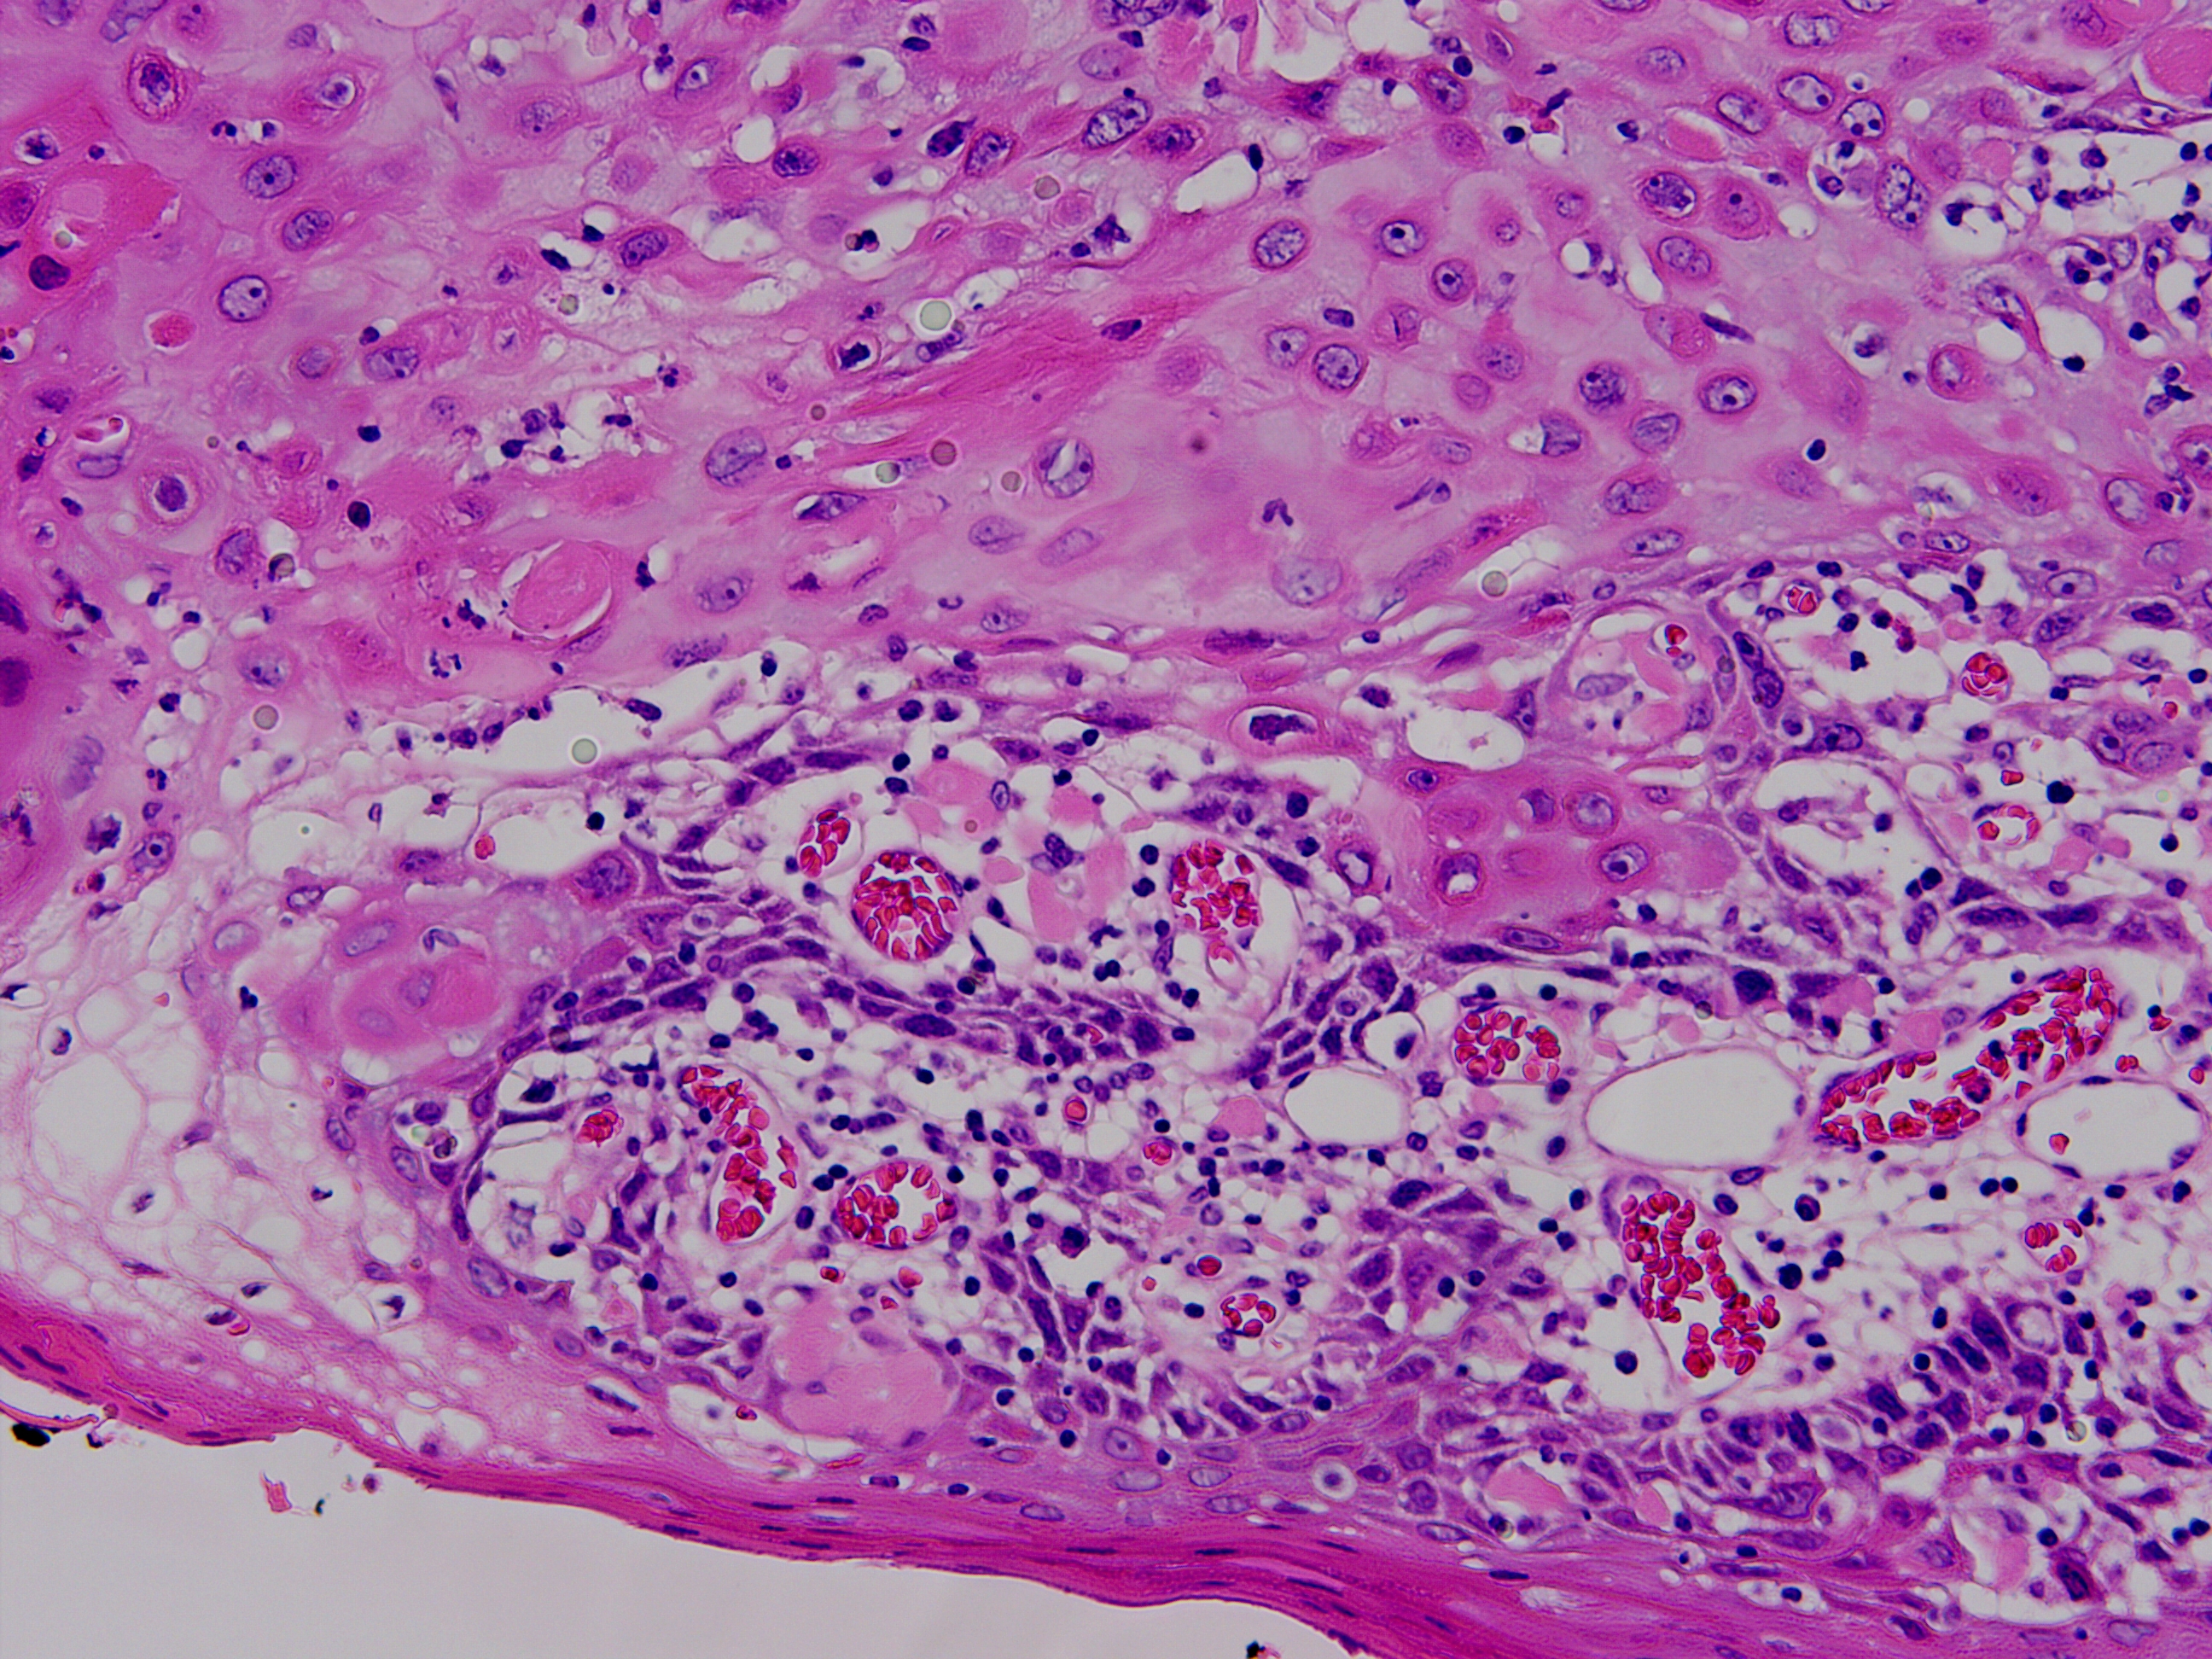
View 1: original magnification x200.
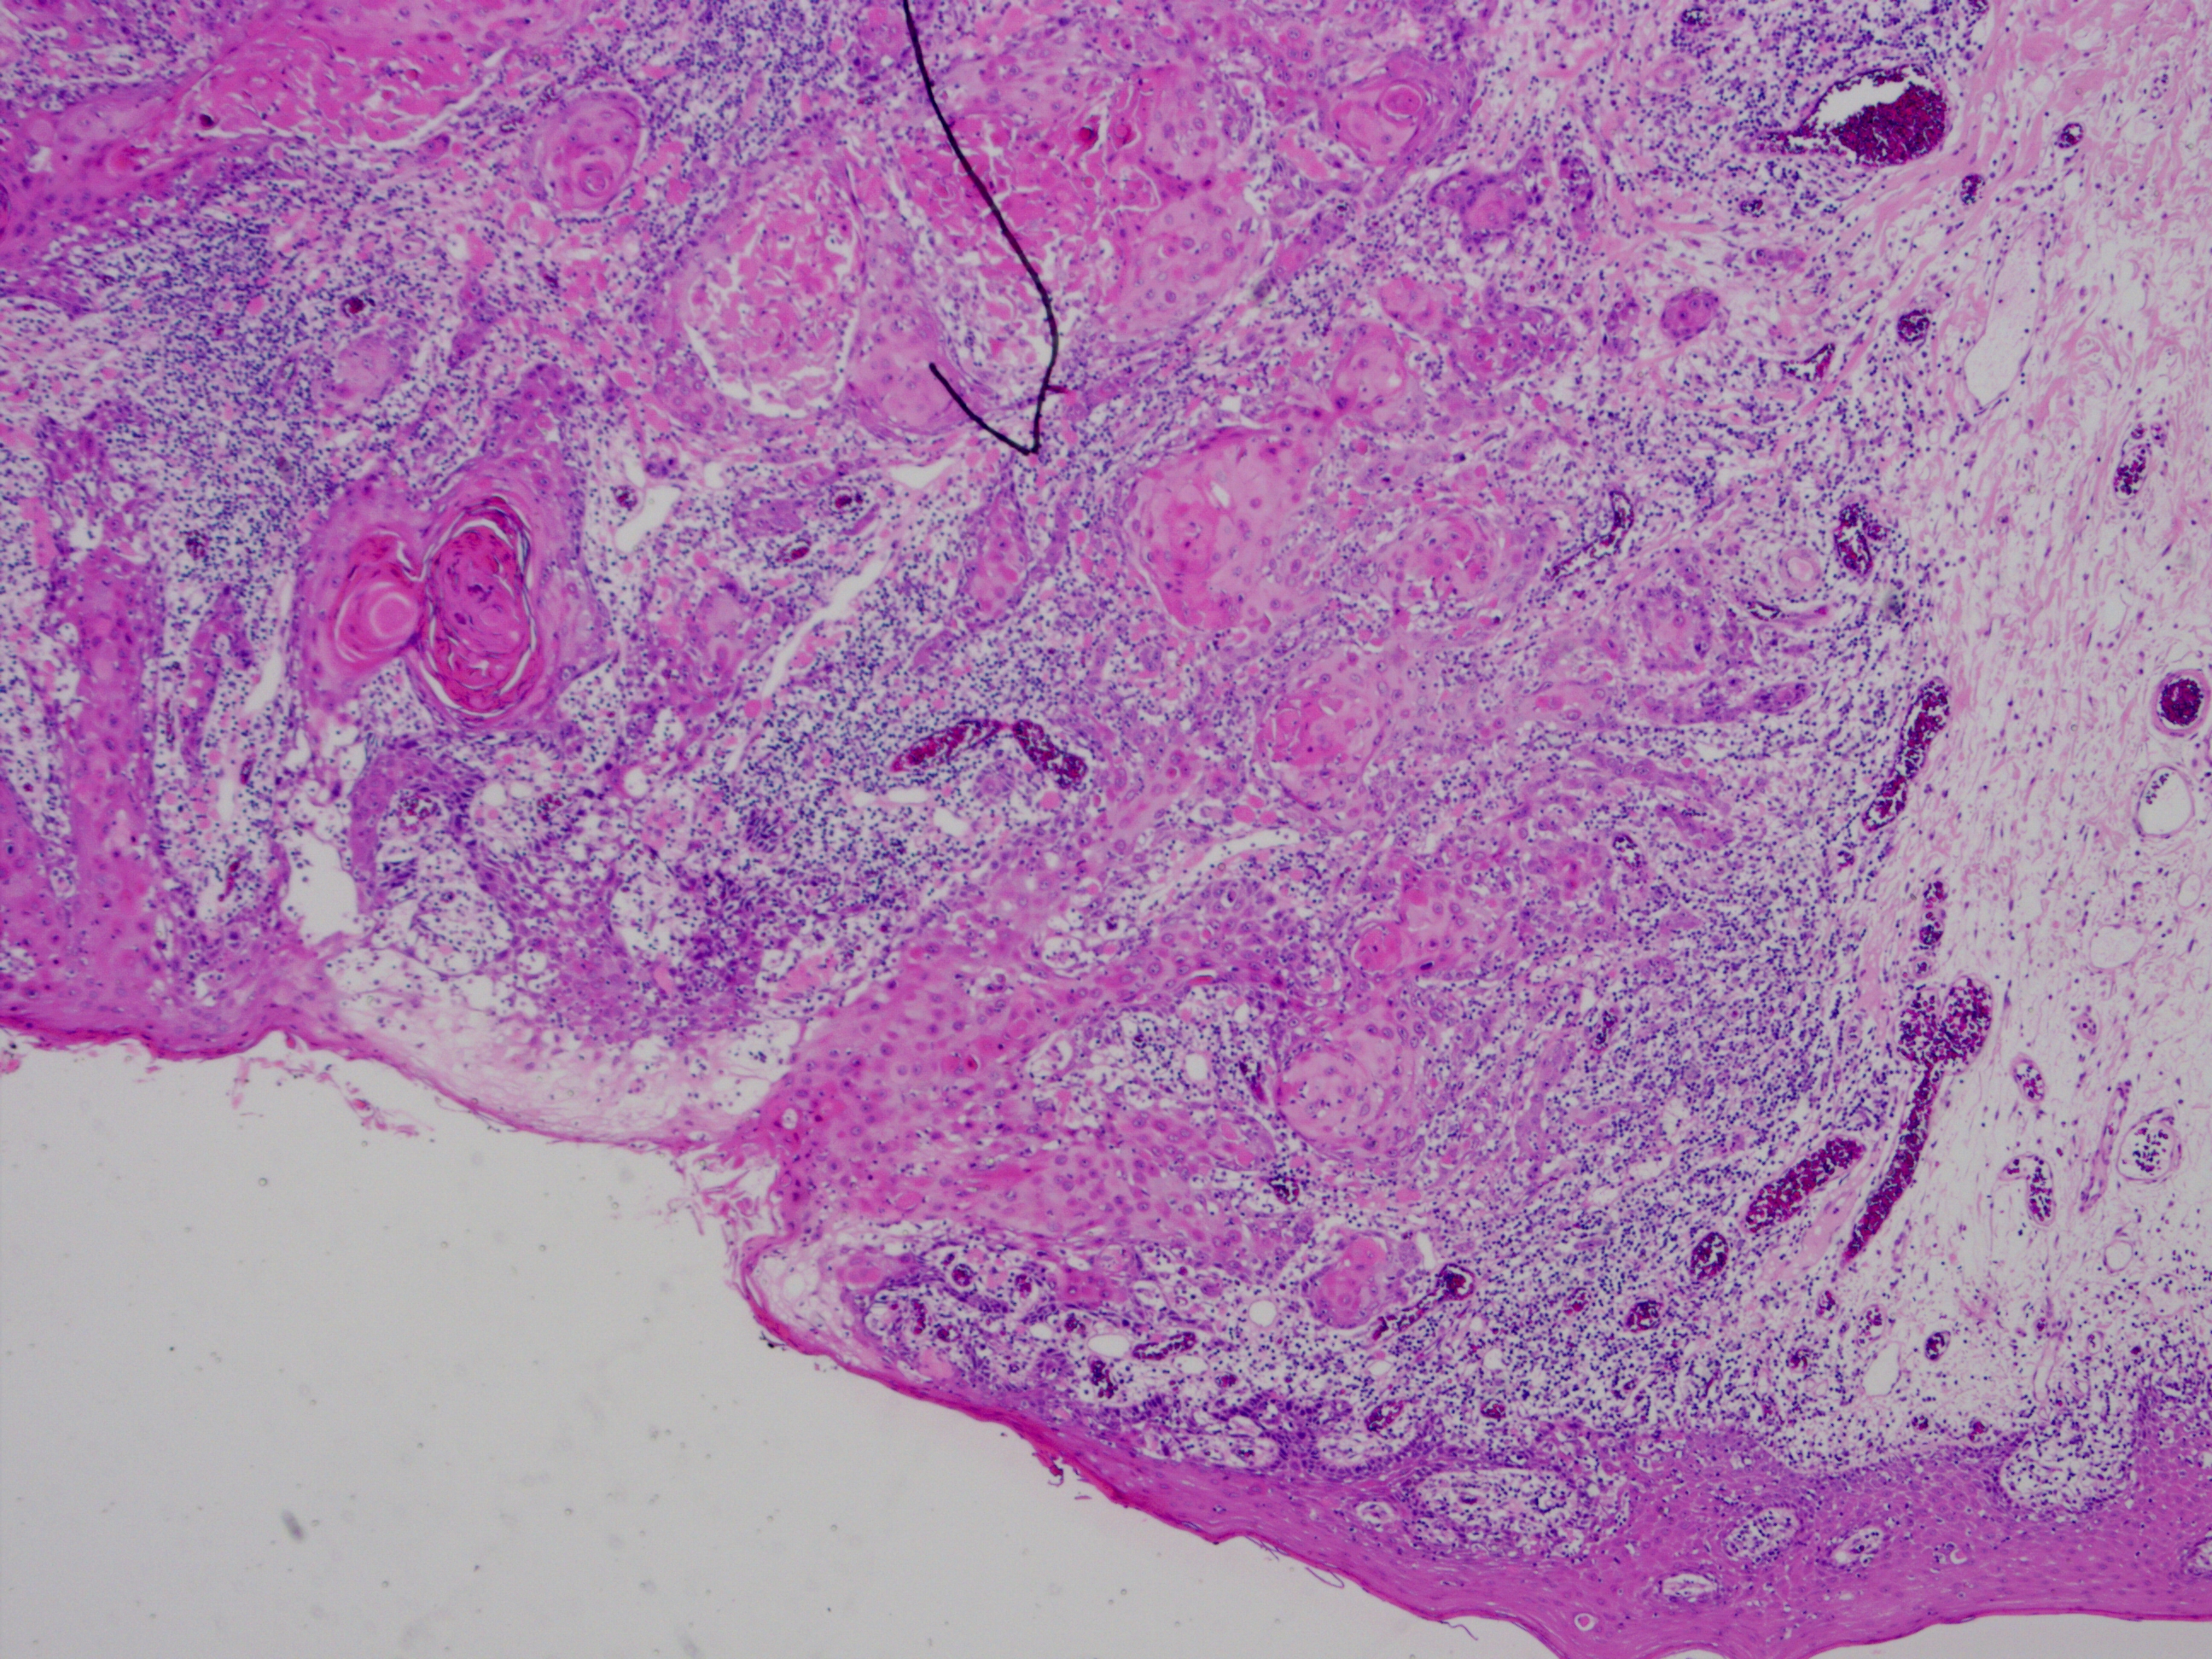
View 2: original magnification x40.
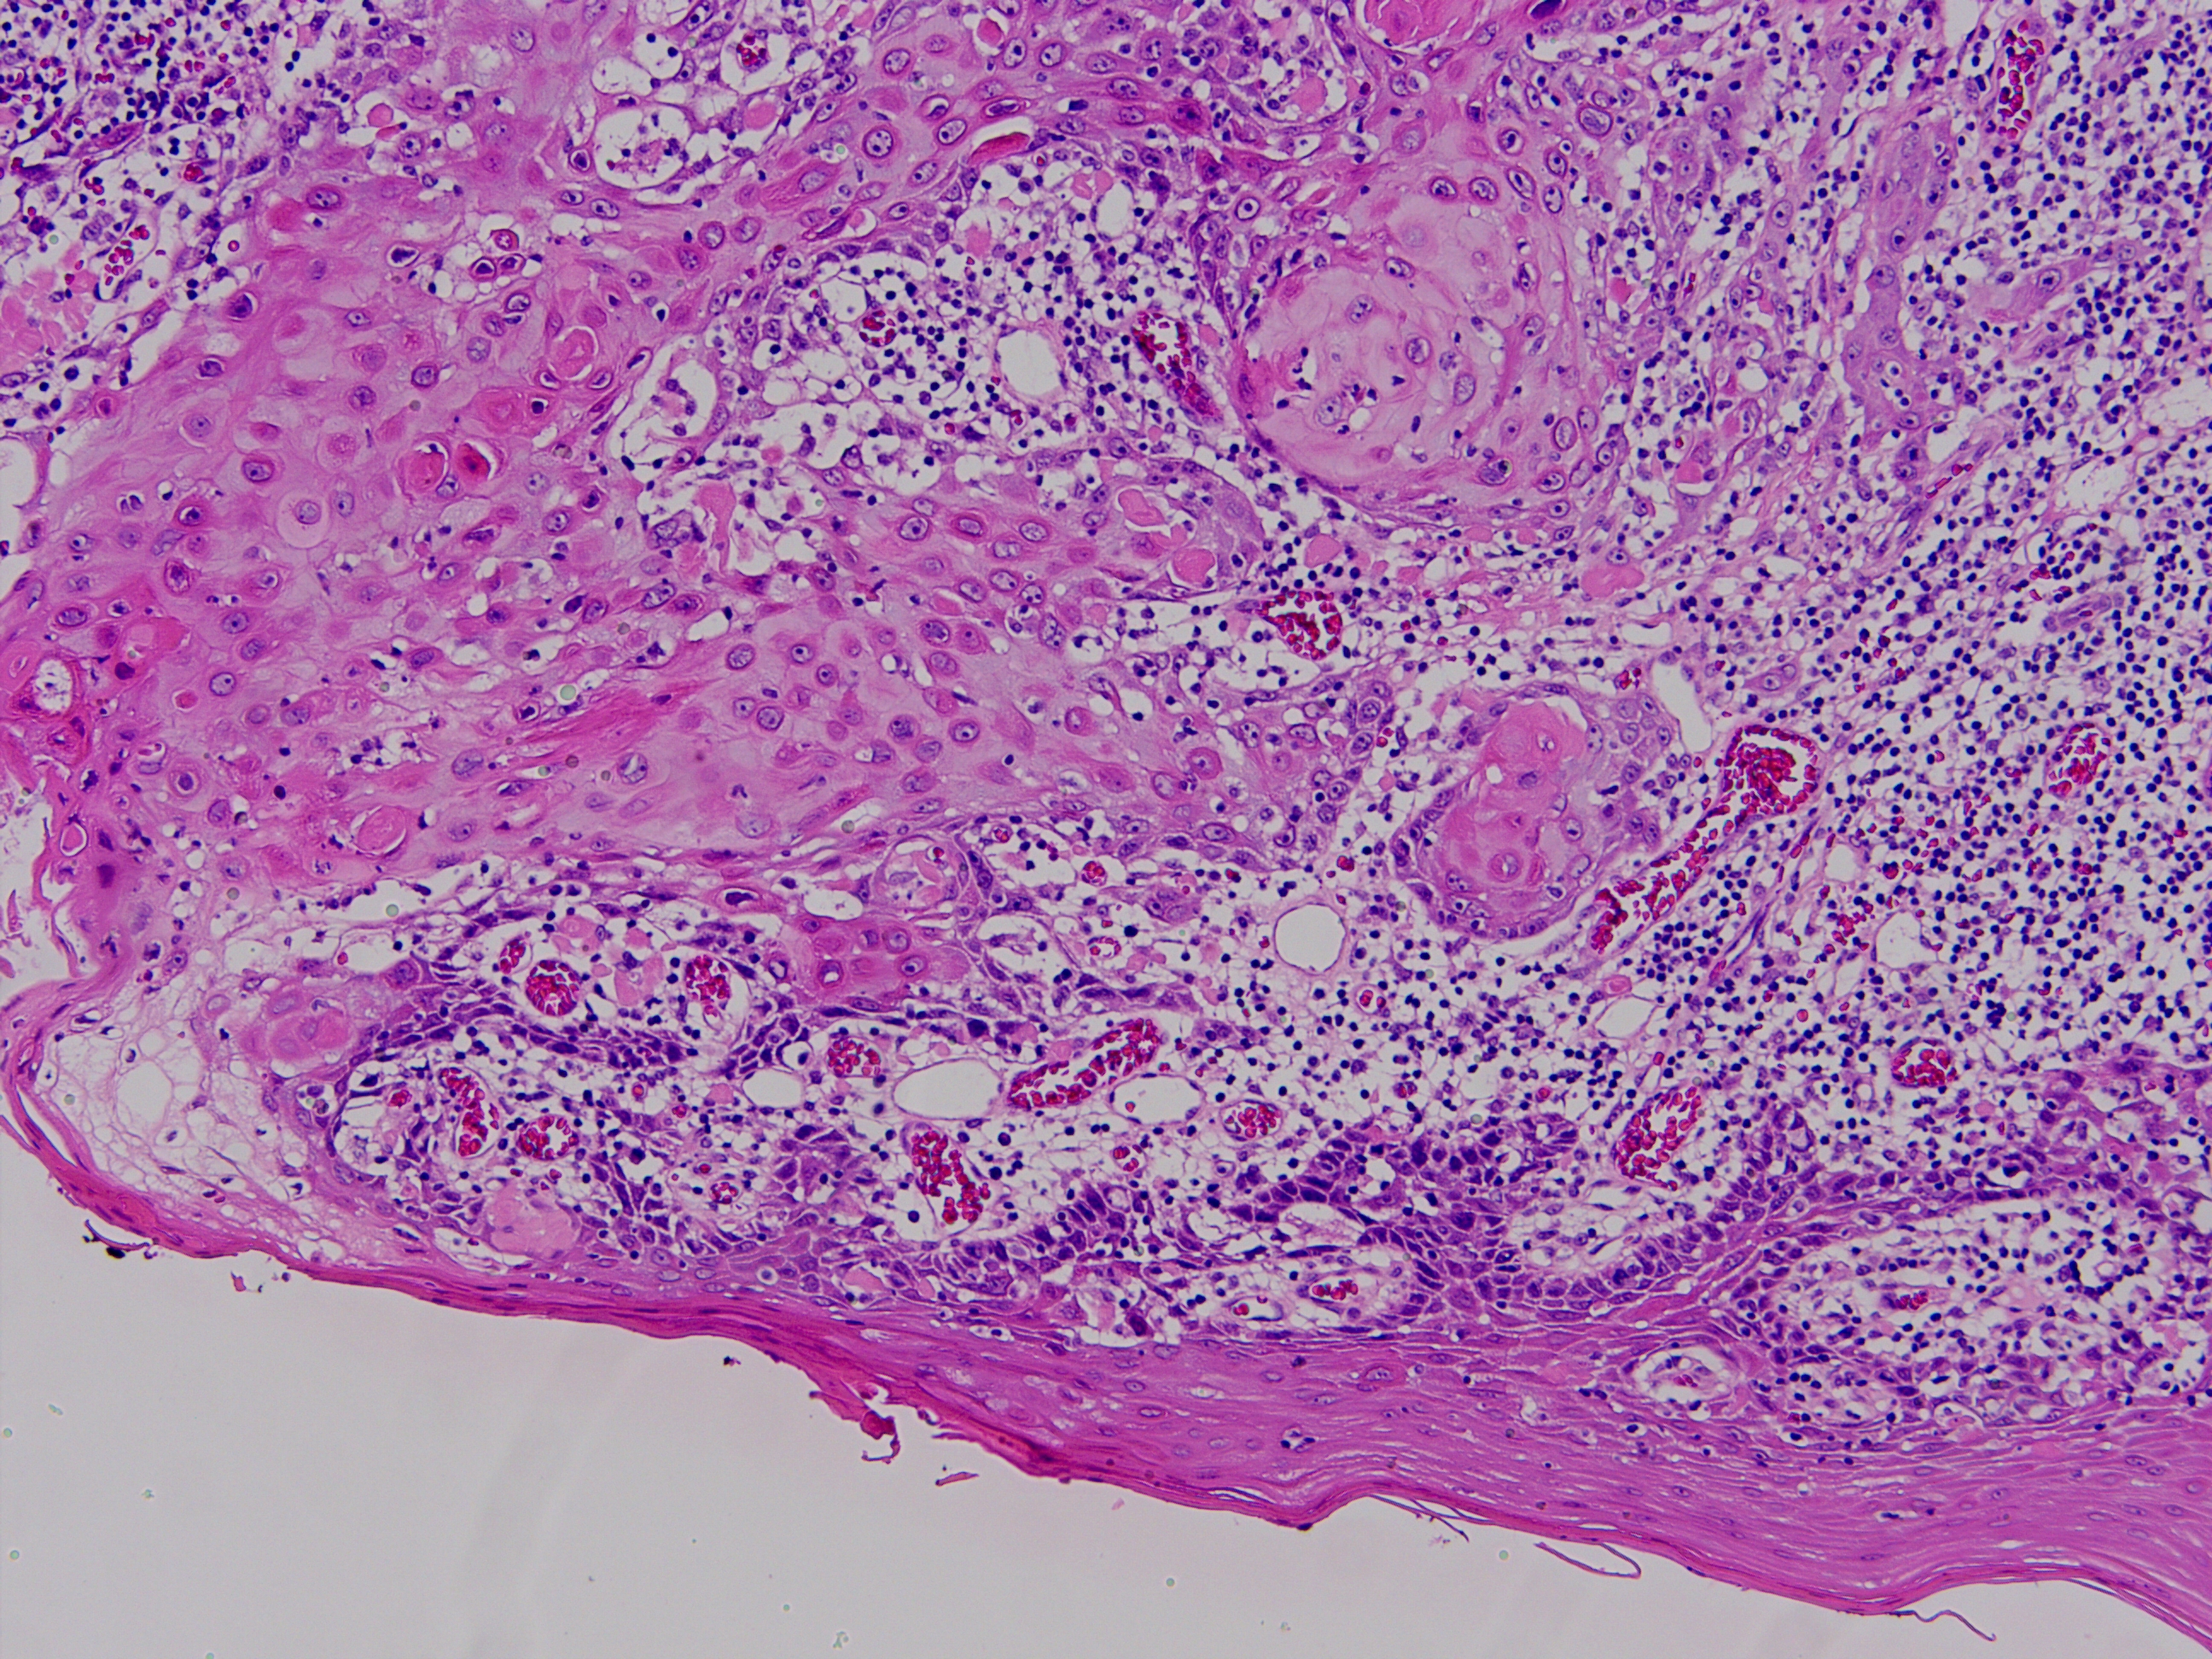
View 3: original magnification x100.
Light microscopy, hematoxylin and eosin stain, tissue from the buccal mucosa. In view is the tumor.
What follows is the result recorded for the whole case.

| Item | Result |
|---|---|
| Diagnosis | oral squamous cell carcinoma |
| Differentiation | well differentiated |